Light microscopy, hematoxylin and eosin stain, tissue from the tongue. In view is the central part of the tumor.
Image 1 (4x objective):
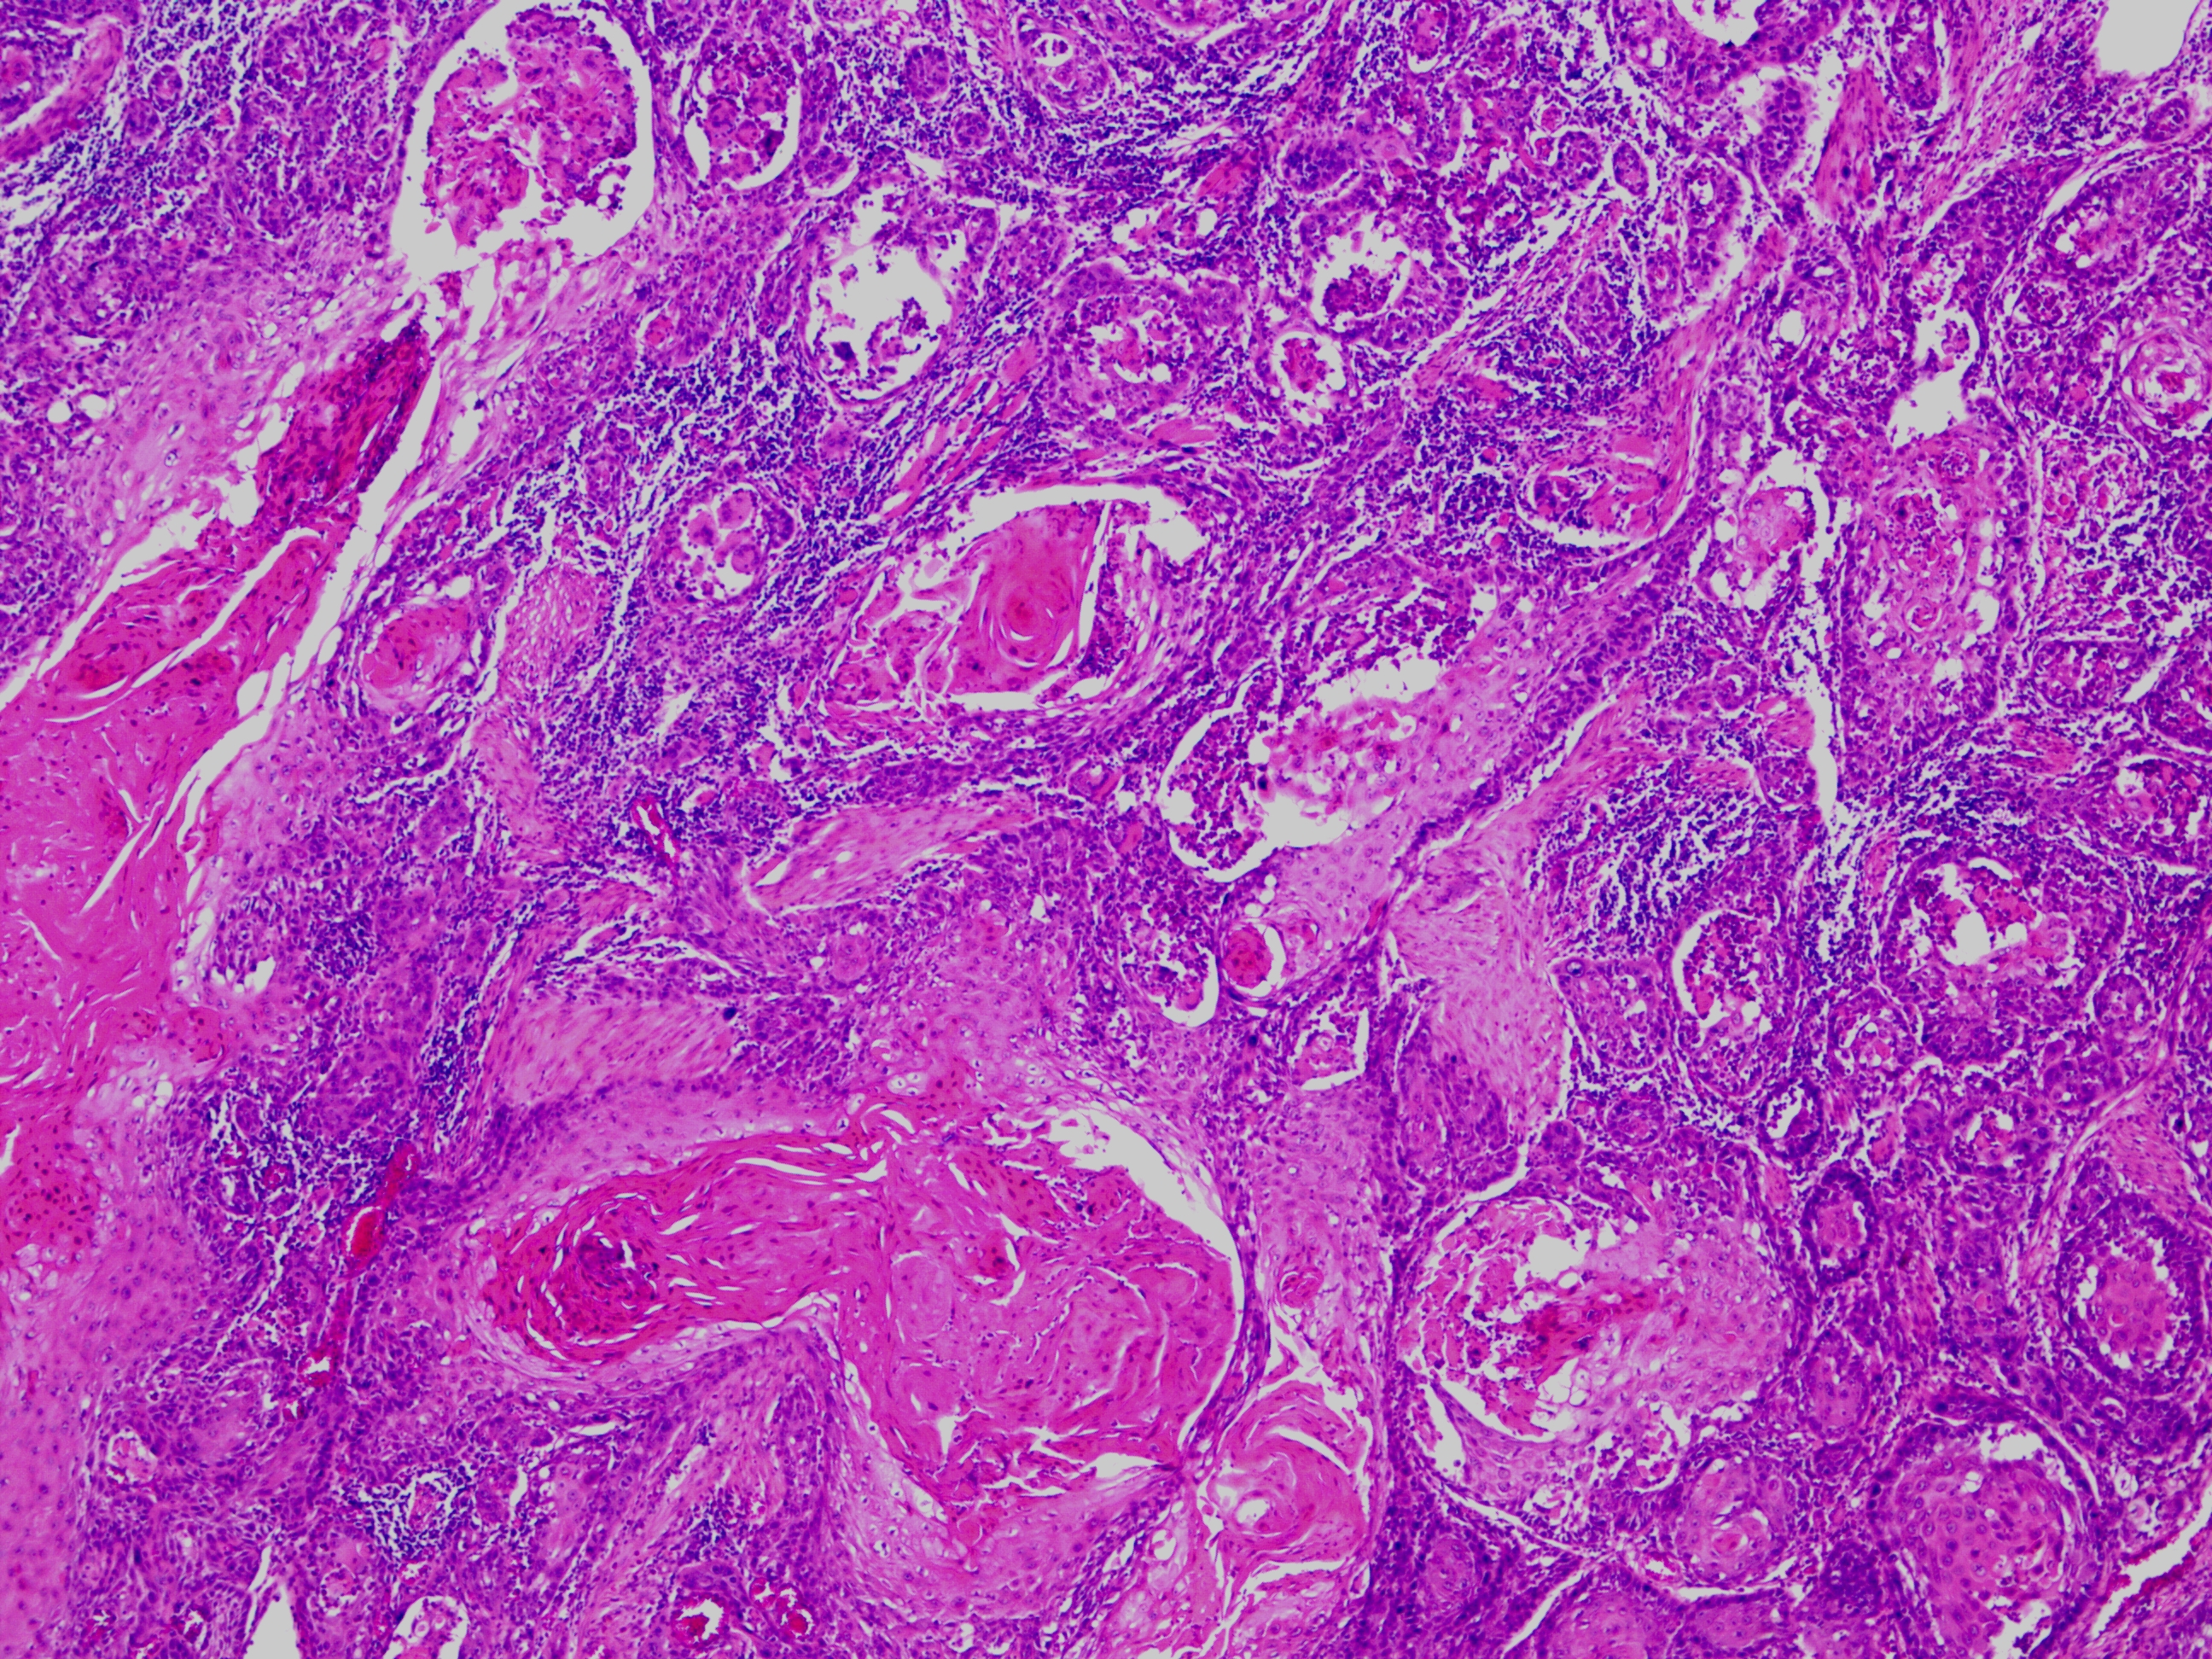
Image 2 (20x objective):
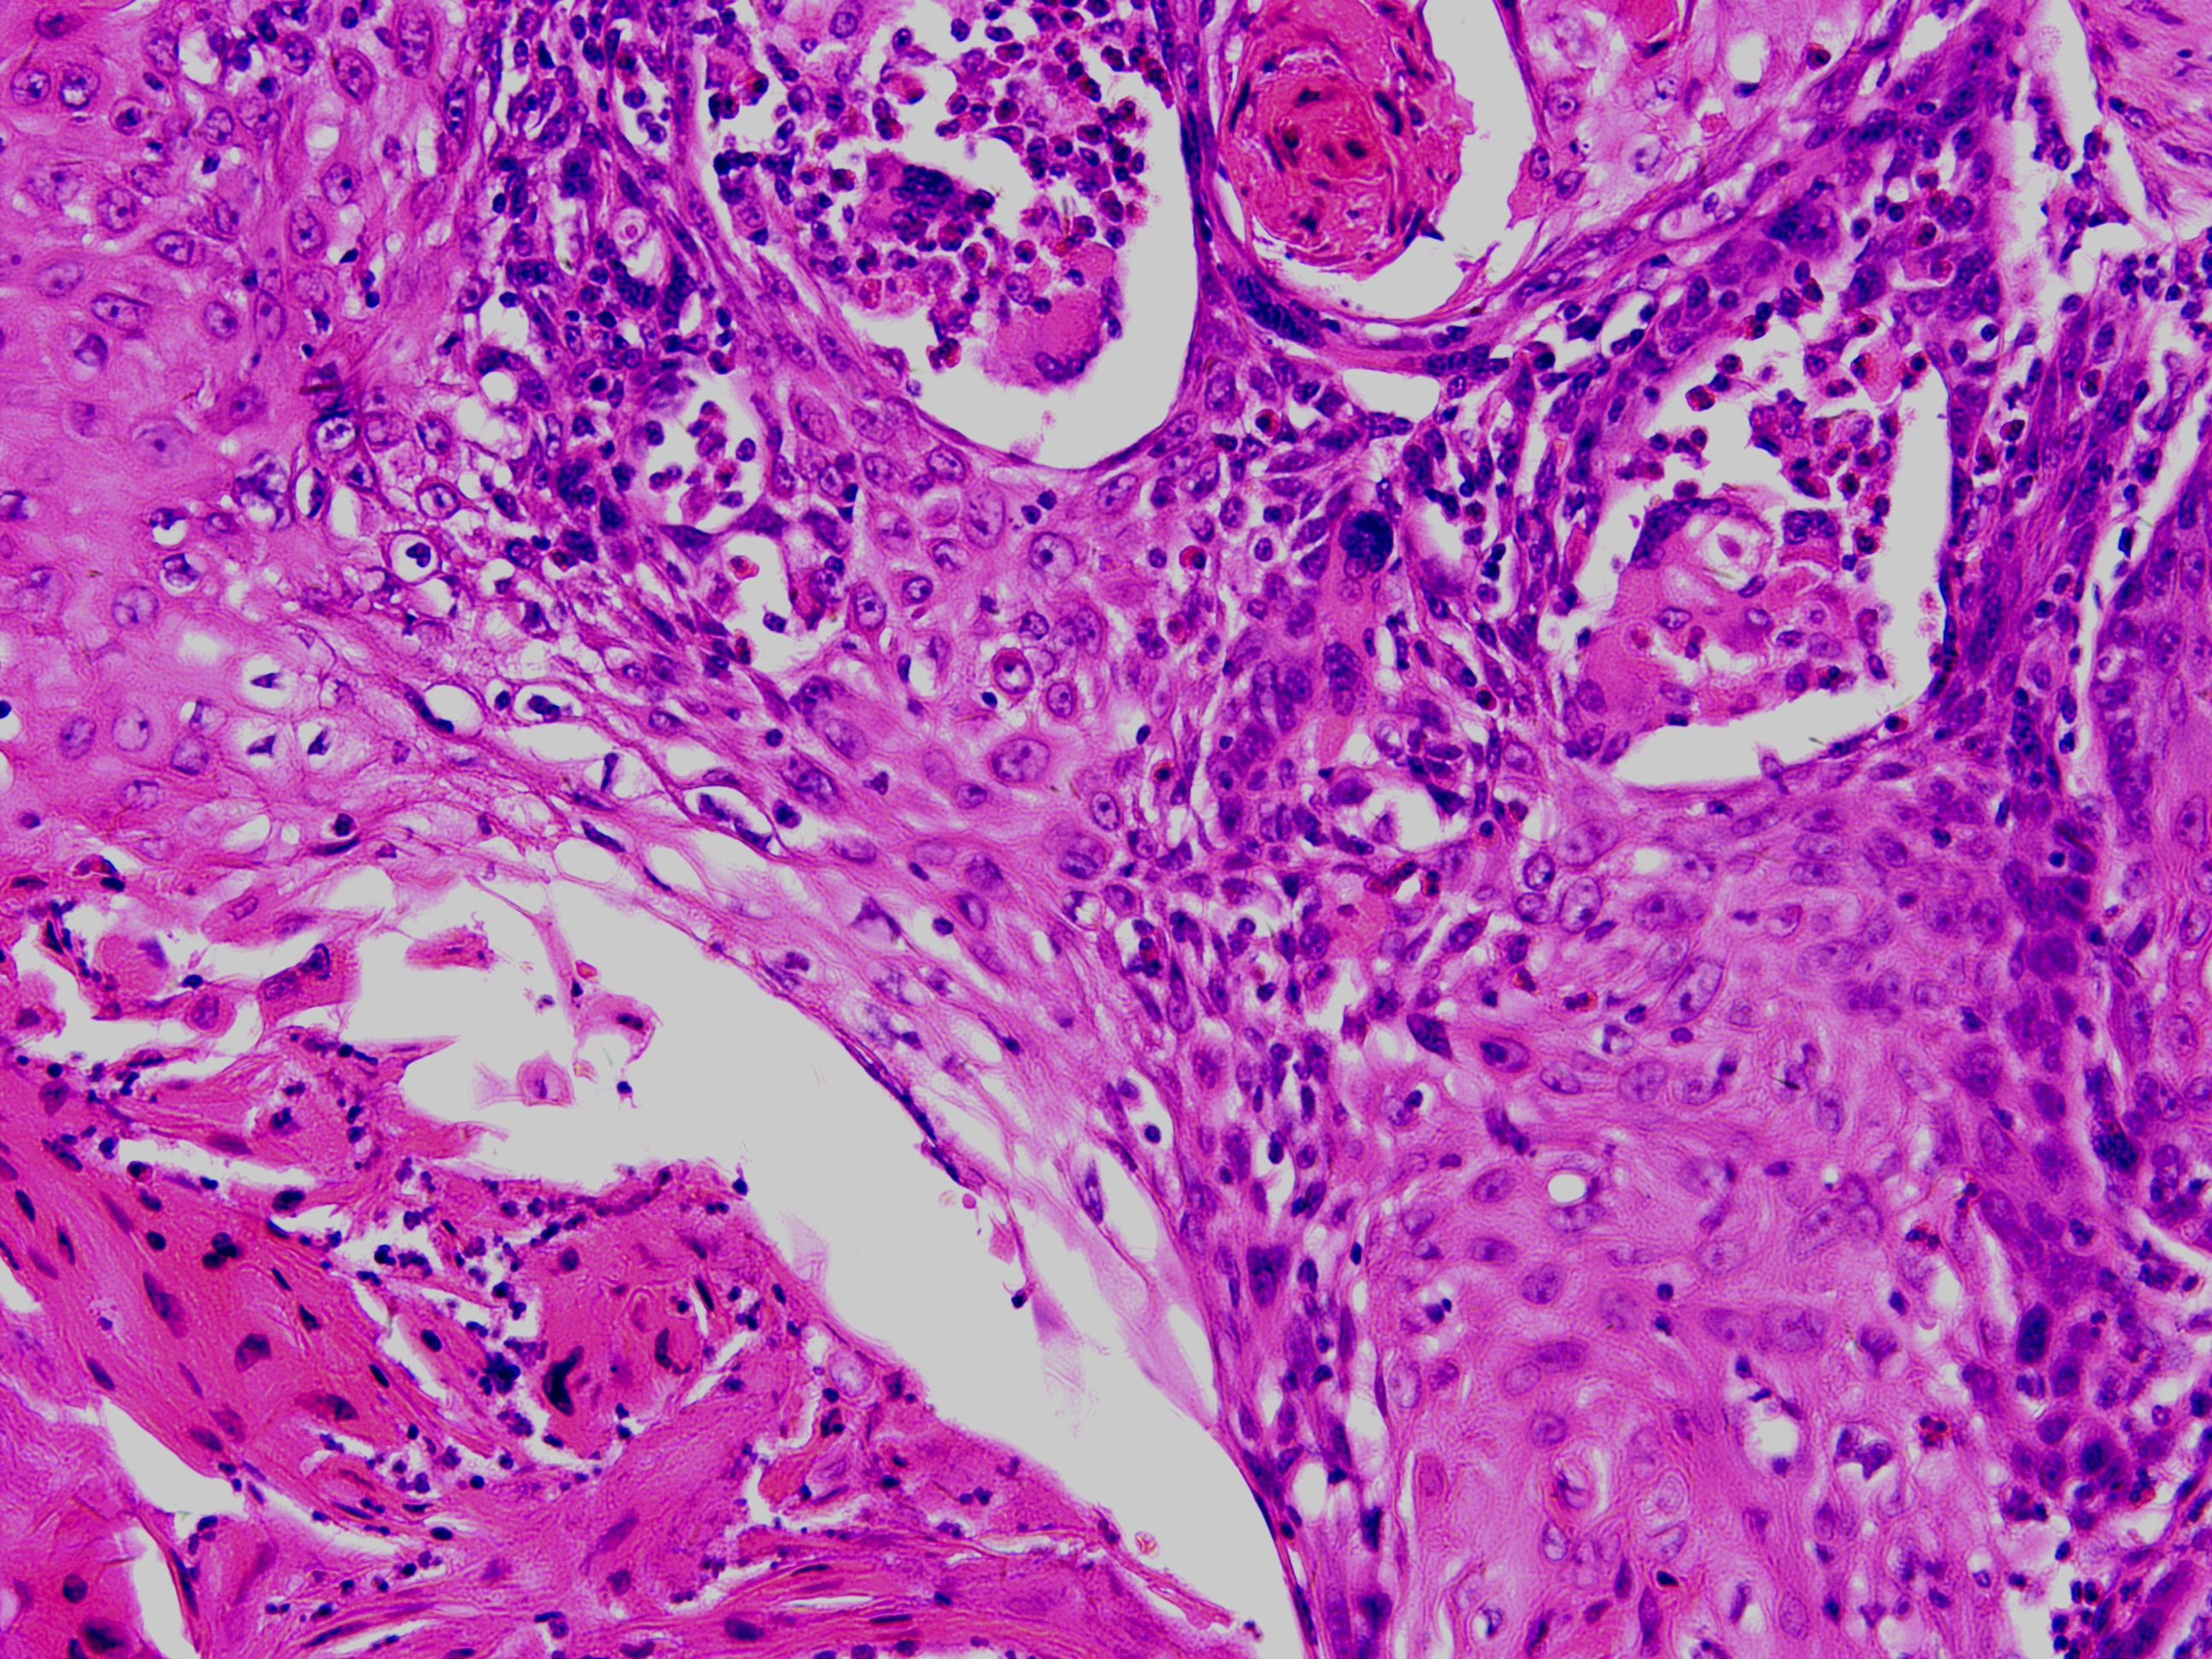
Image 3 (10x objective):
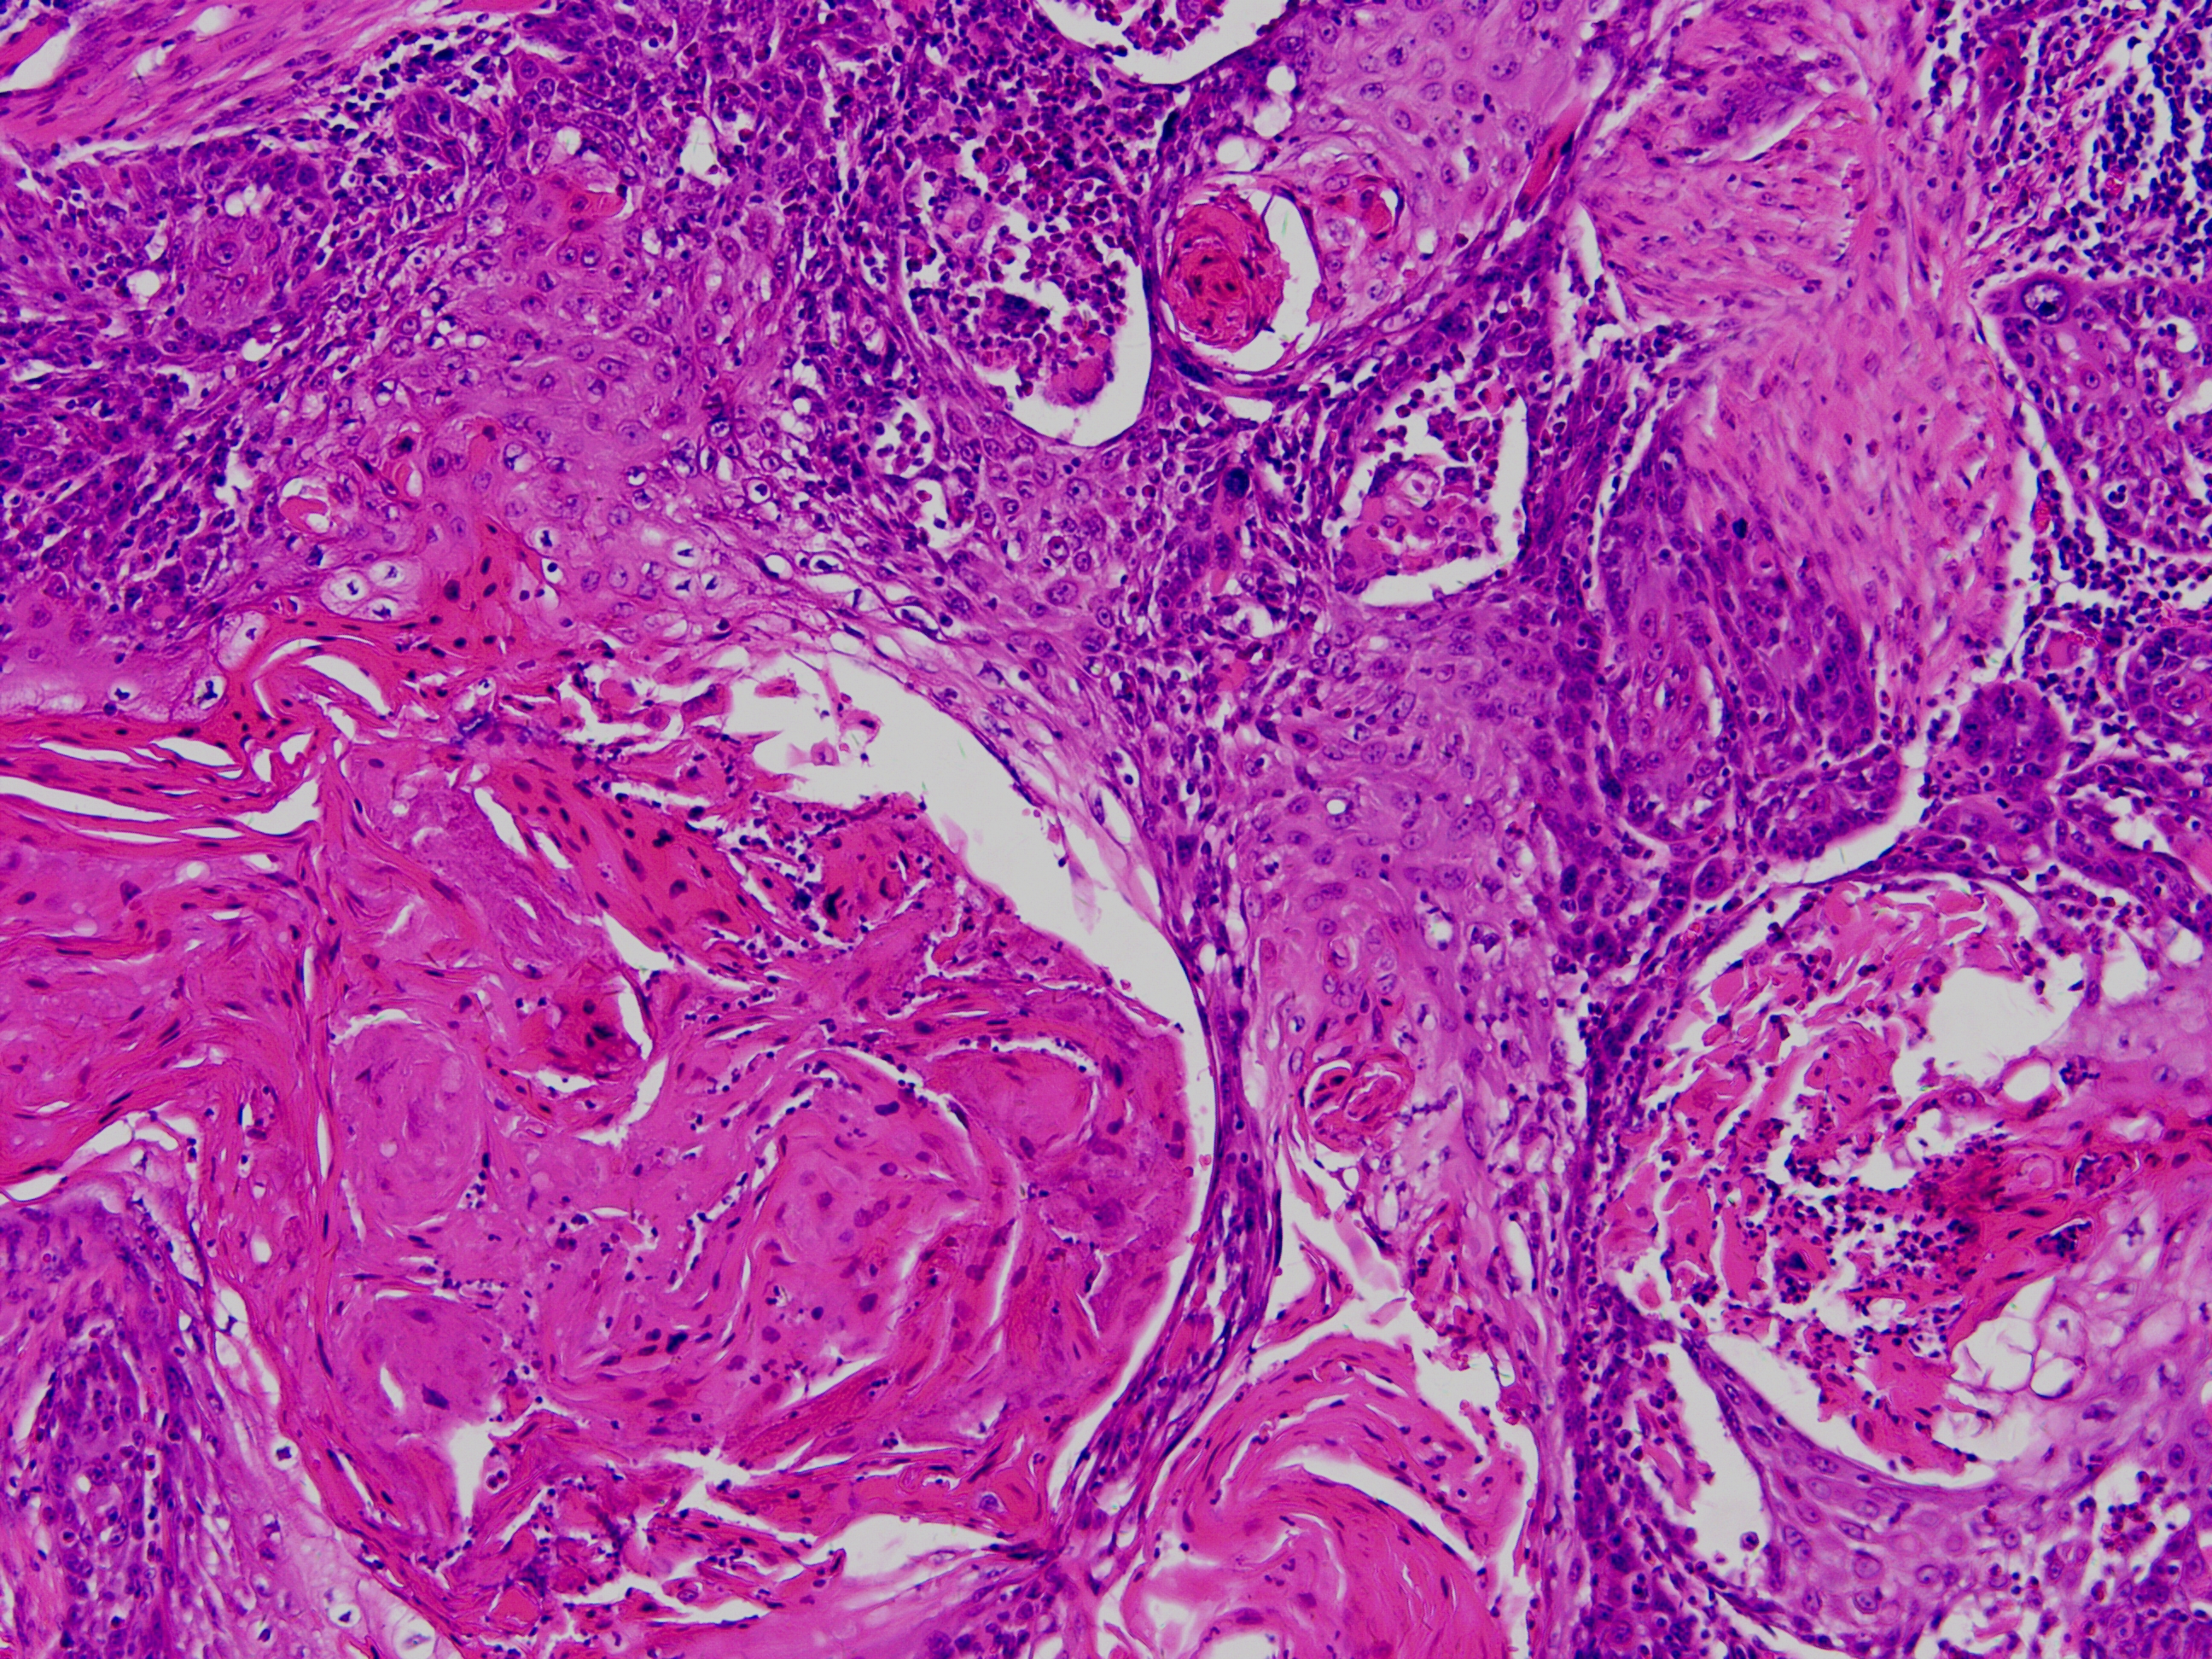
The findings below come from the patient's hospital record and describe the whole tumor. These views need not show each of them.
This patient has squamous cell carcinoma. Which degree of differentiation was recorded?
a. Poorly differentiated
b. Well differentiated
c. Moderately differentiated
Answer: b. Well differentiated.
The patient's record lists perineural invasion. There is no record of intravascular tumor emboli or lymph node metastasis. The record gives the surgical margin as clear of tumor.